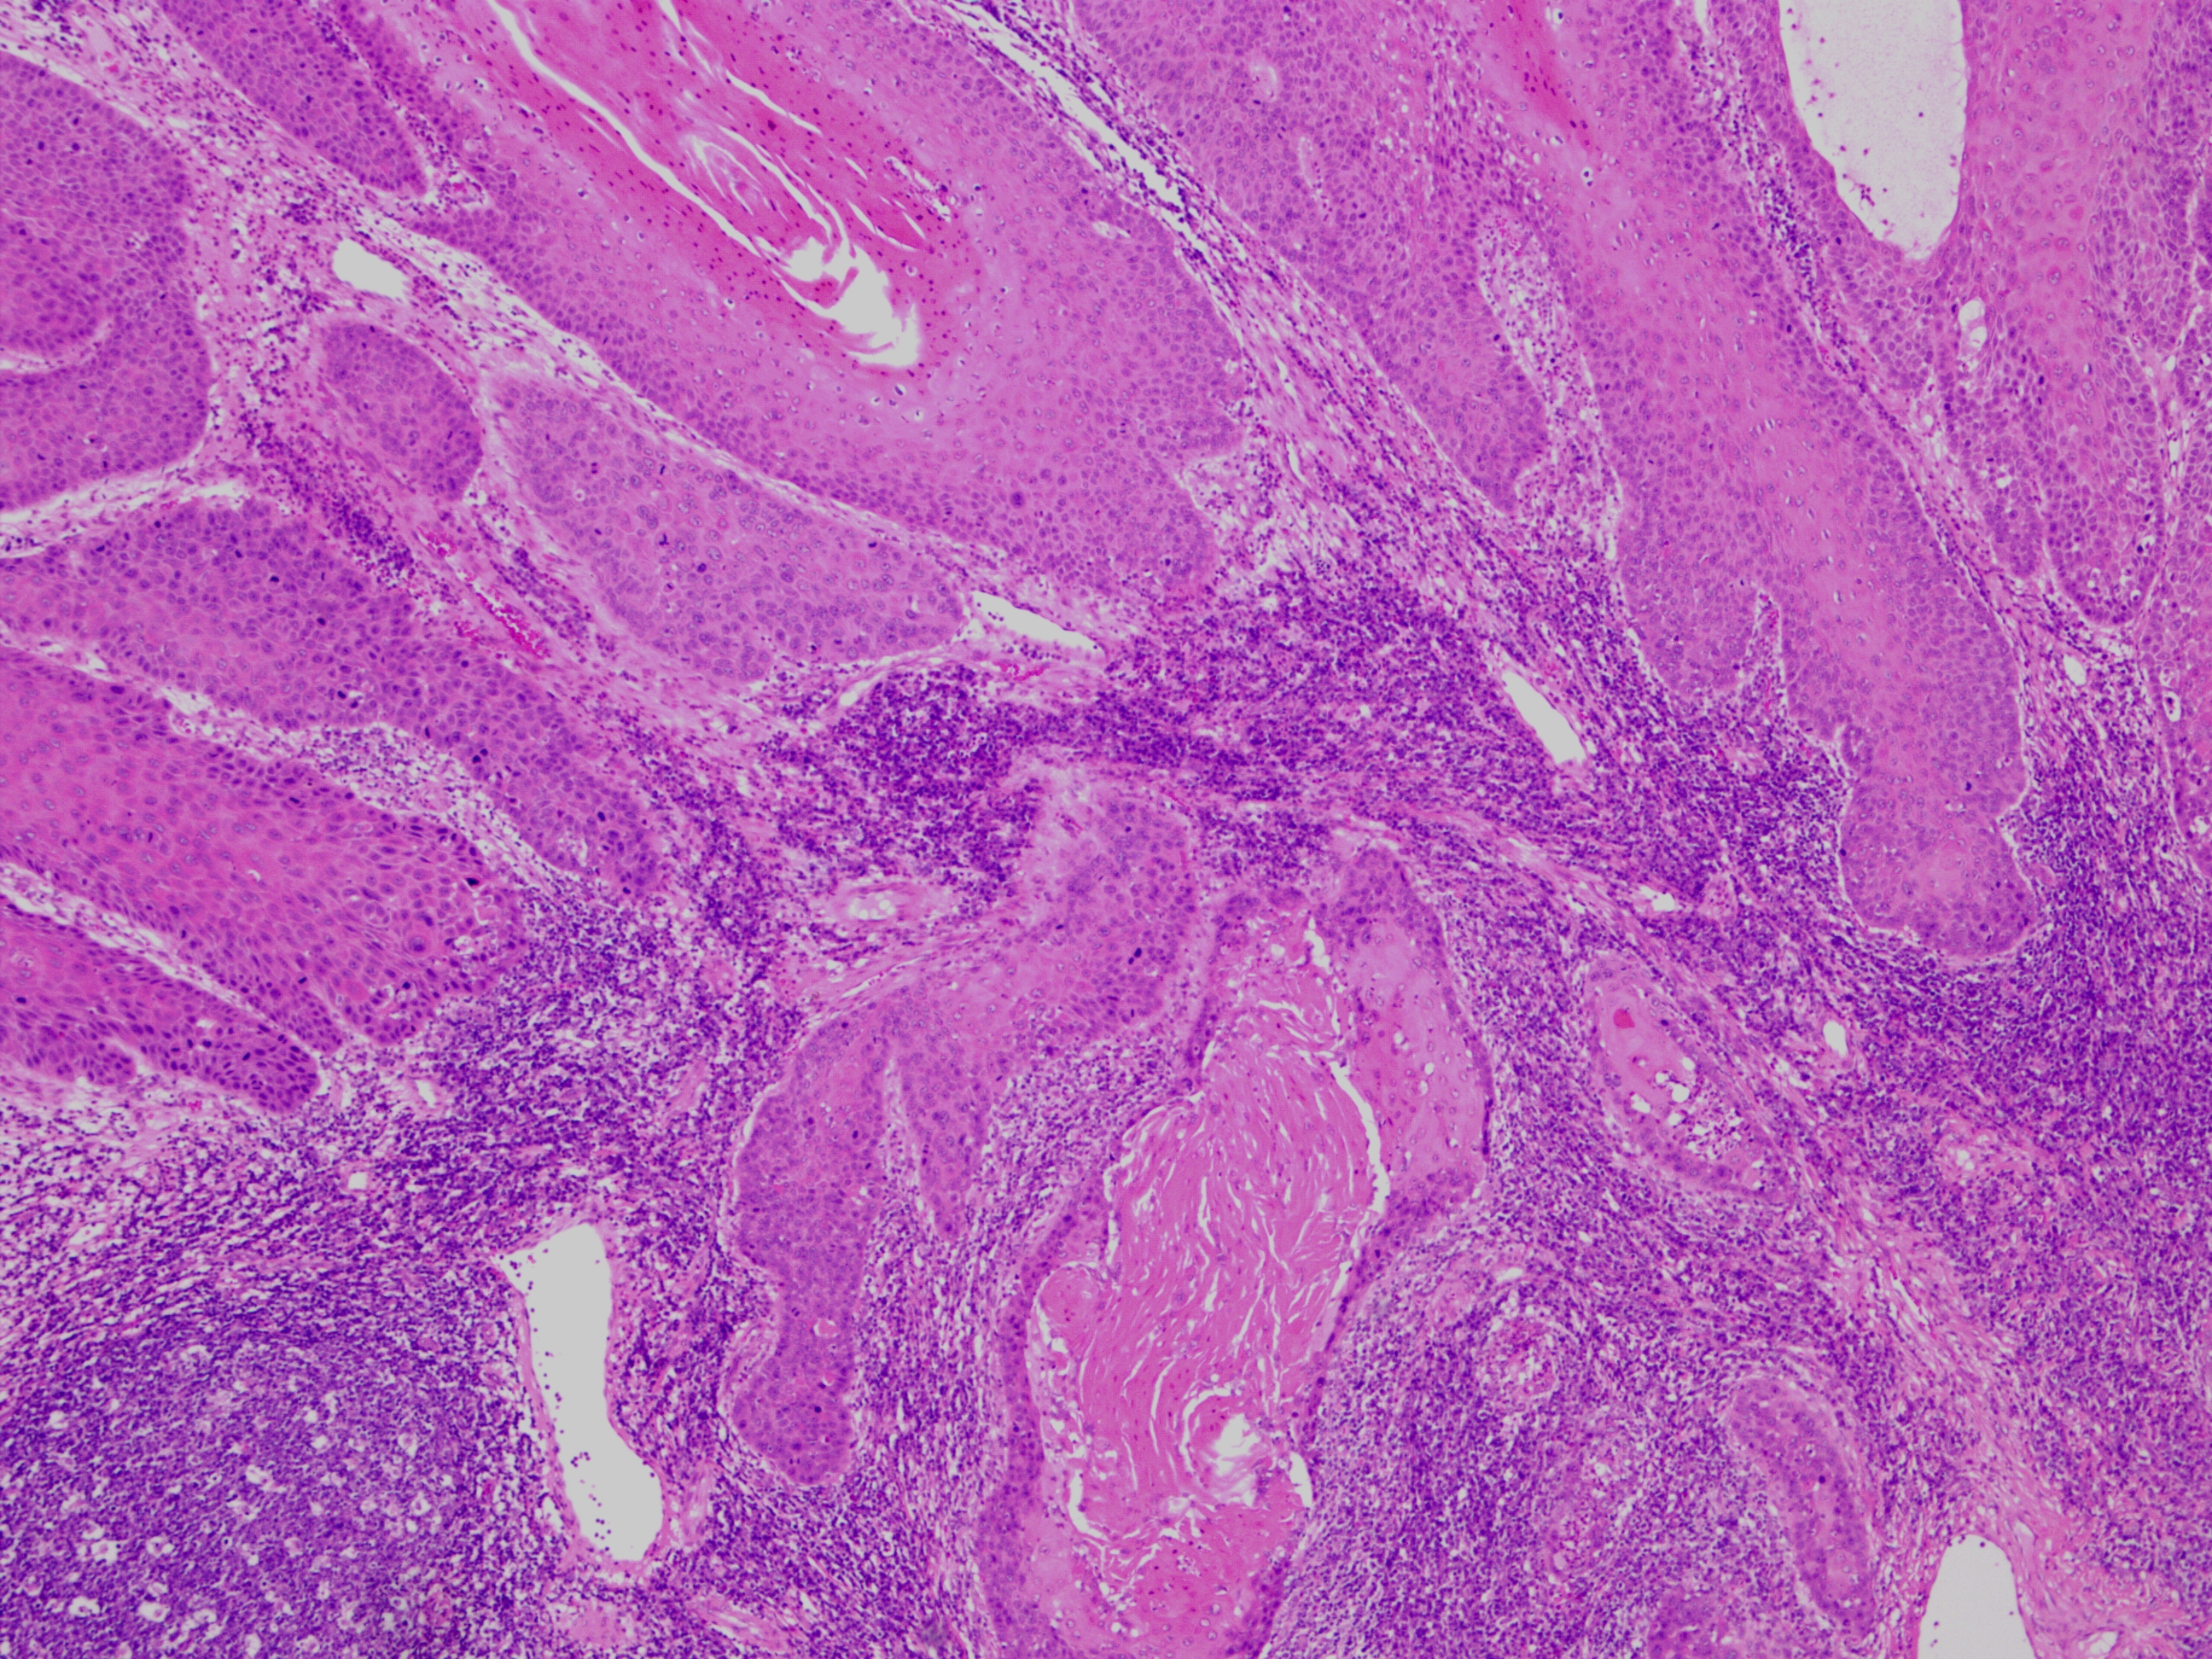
Figure 1. H&E, 4× objective.
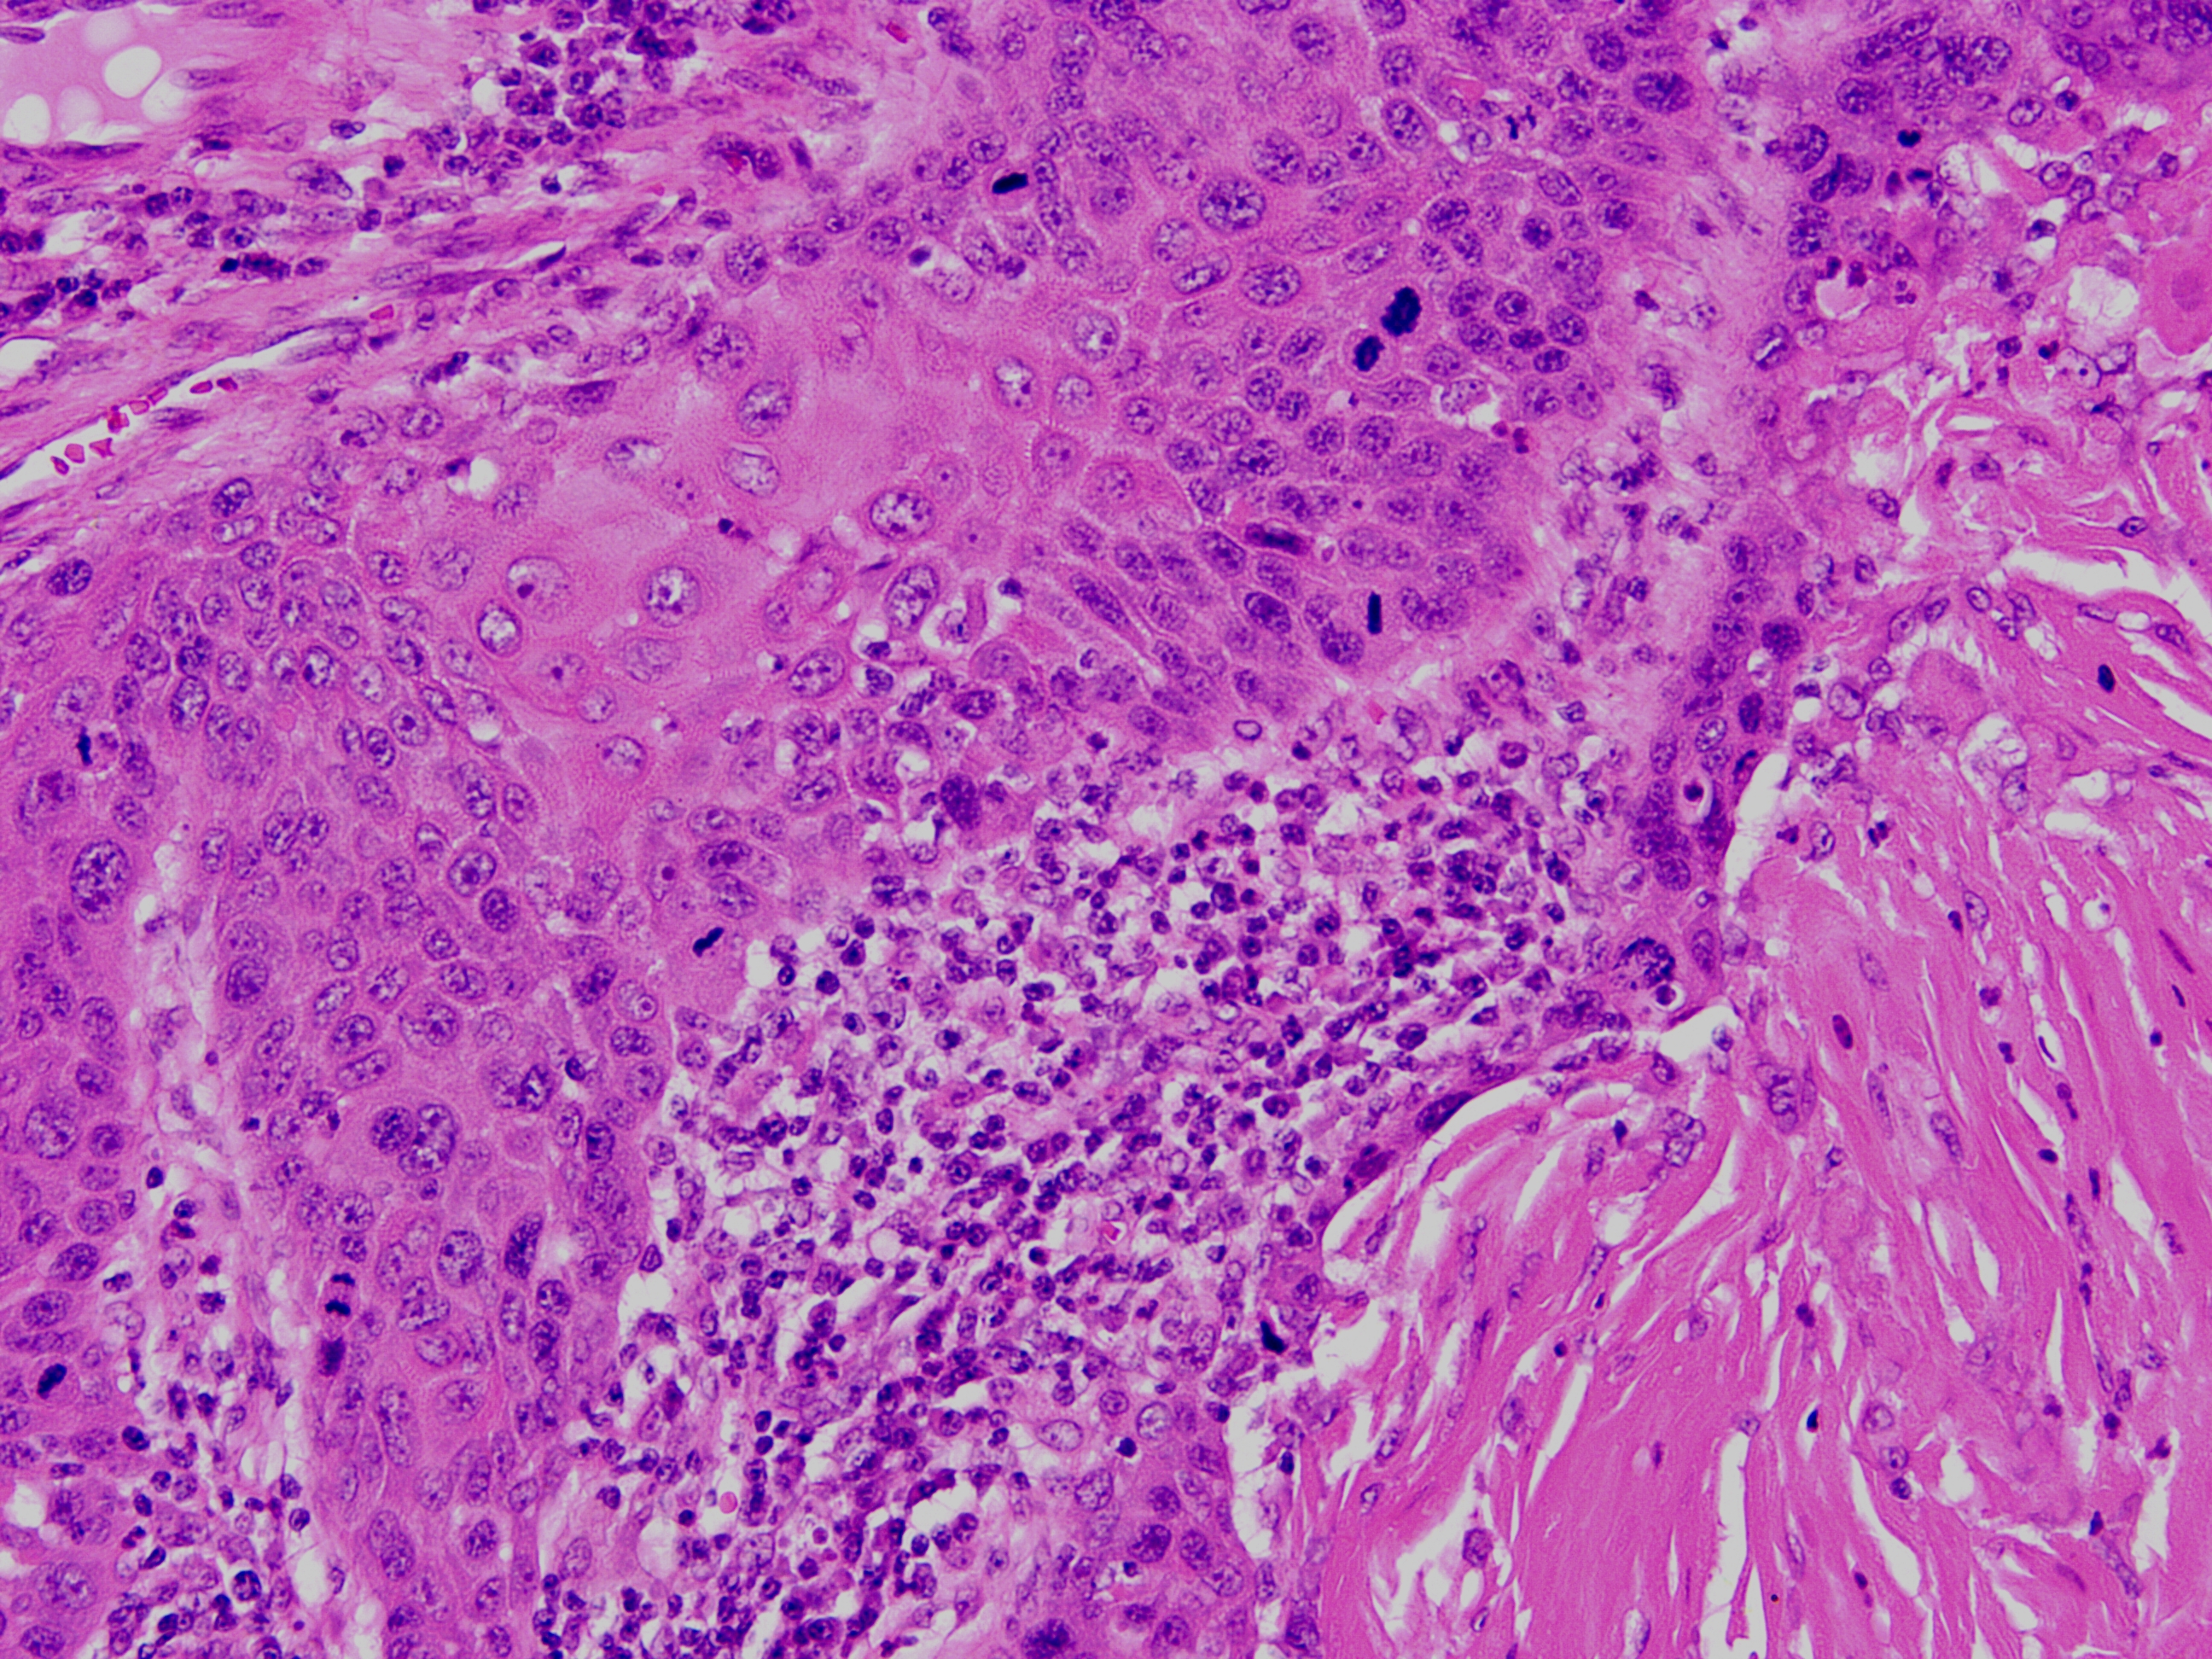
Figure 2. H&E, 20× objective.
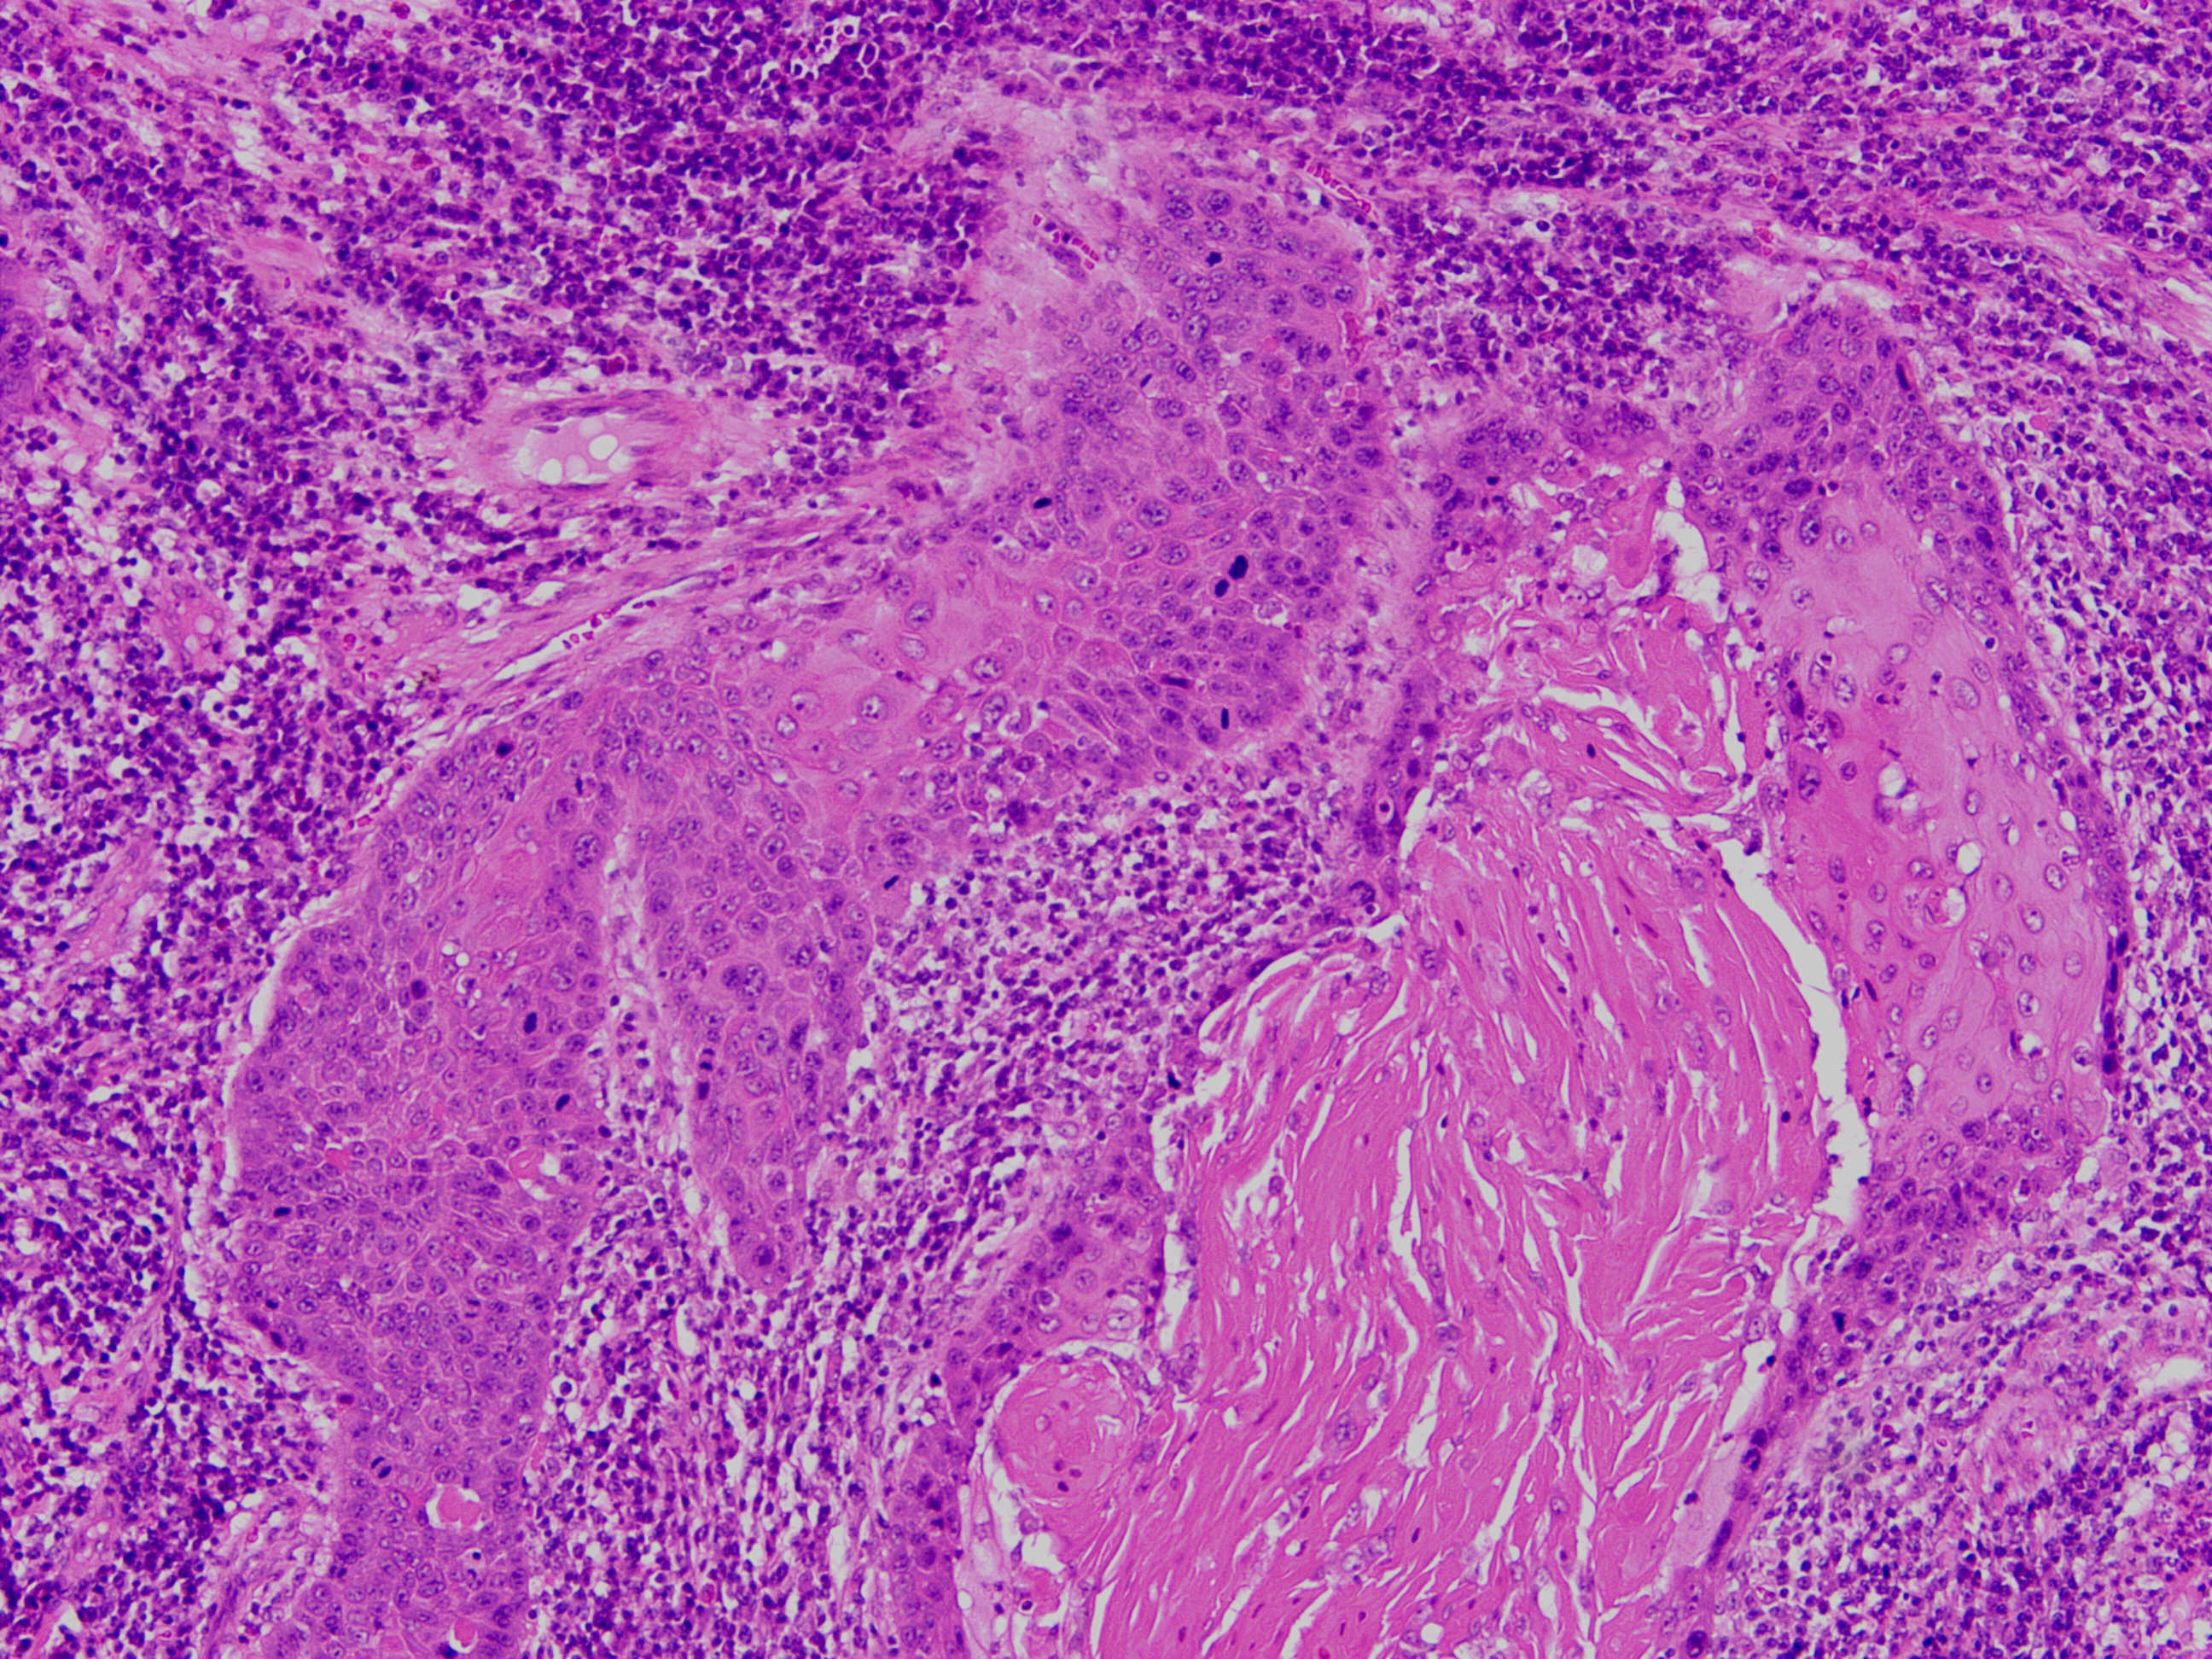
Figure 3. H&E, 10× objective.
Three views of one area: a lesion removed from the tongue, stained with H&E, showing the center of the lesion.
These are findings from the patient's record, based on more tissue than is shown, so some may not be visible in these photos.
The diagnosis is squamous cell carcinoma, moderately differentiated. No evidence of vascular invasion, perineural invasion or lymph node metastasis is recorded. The record gives the resection margin as negative.